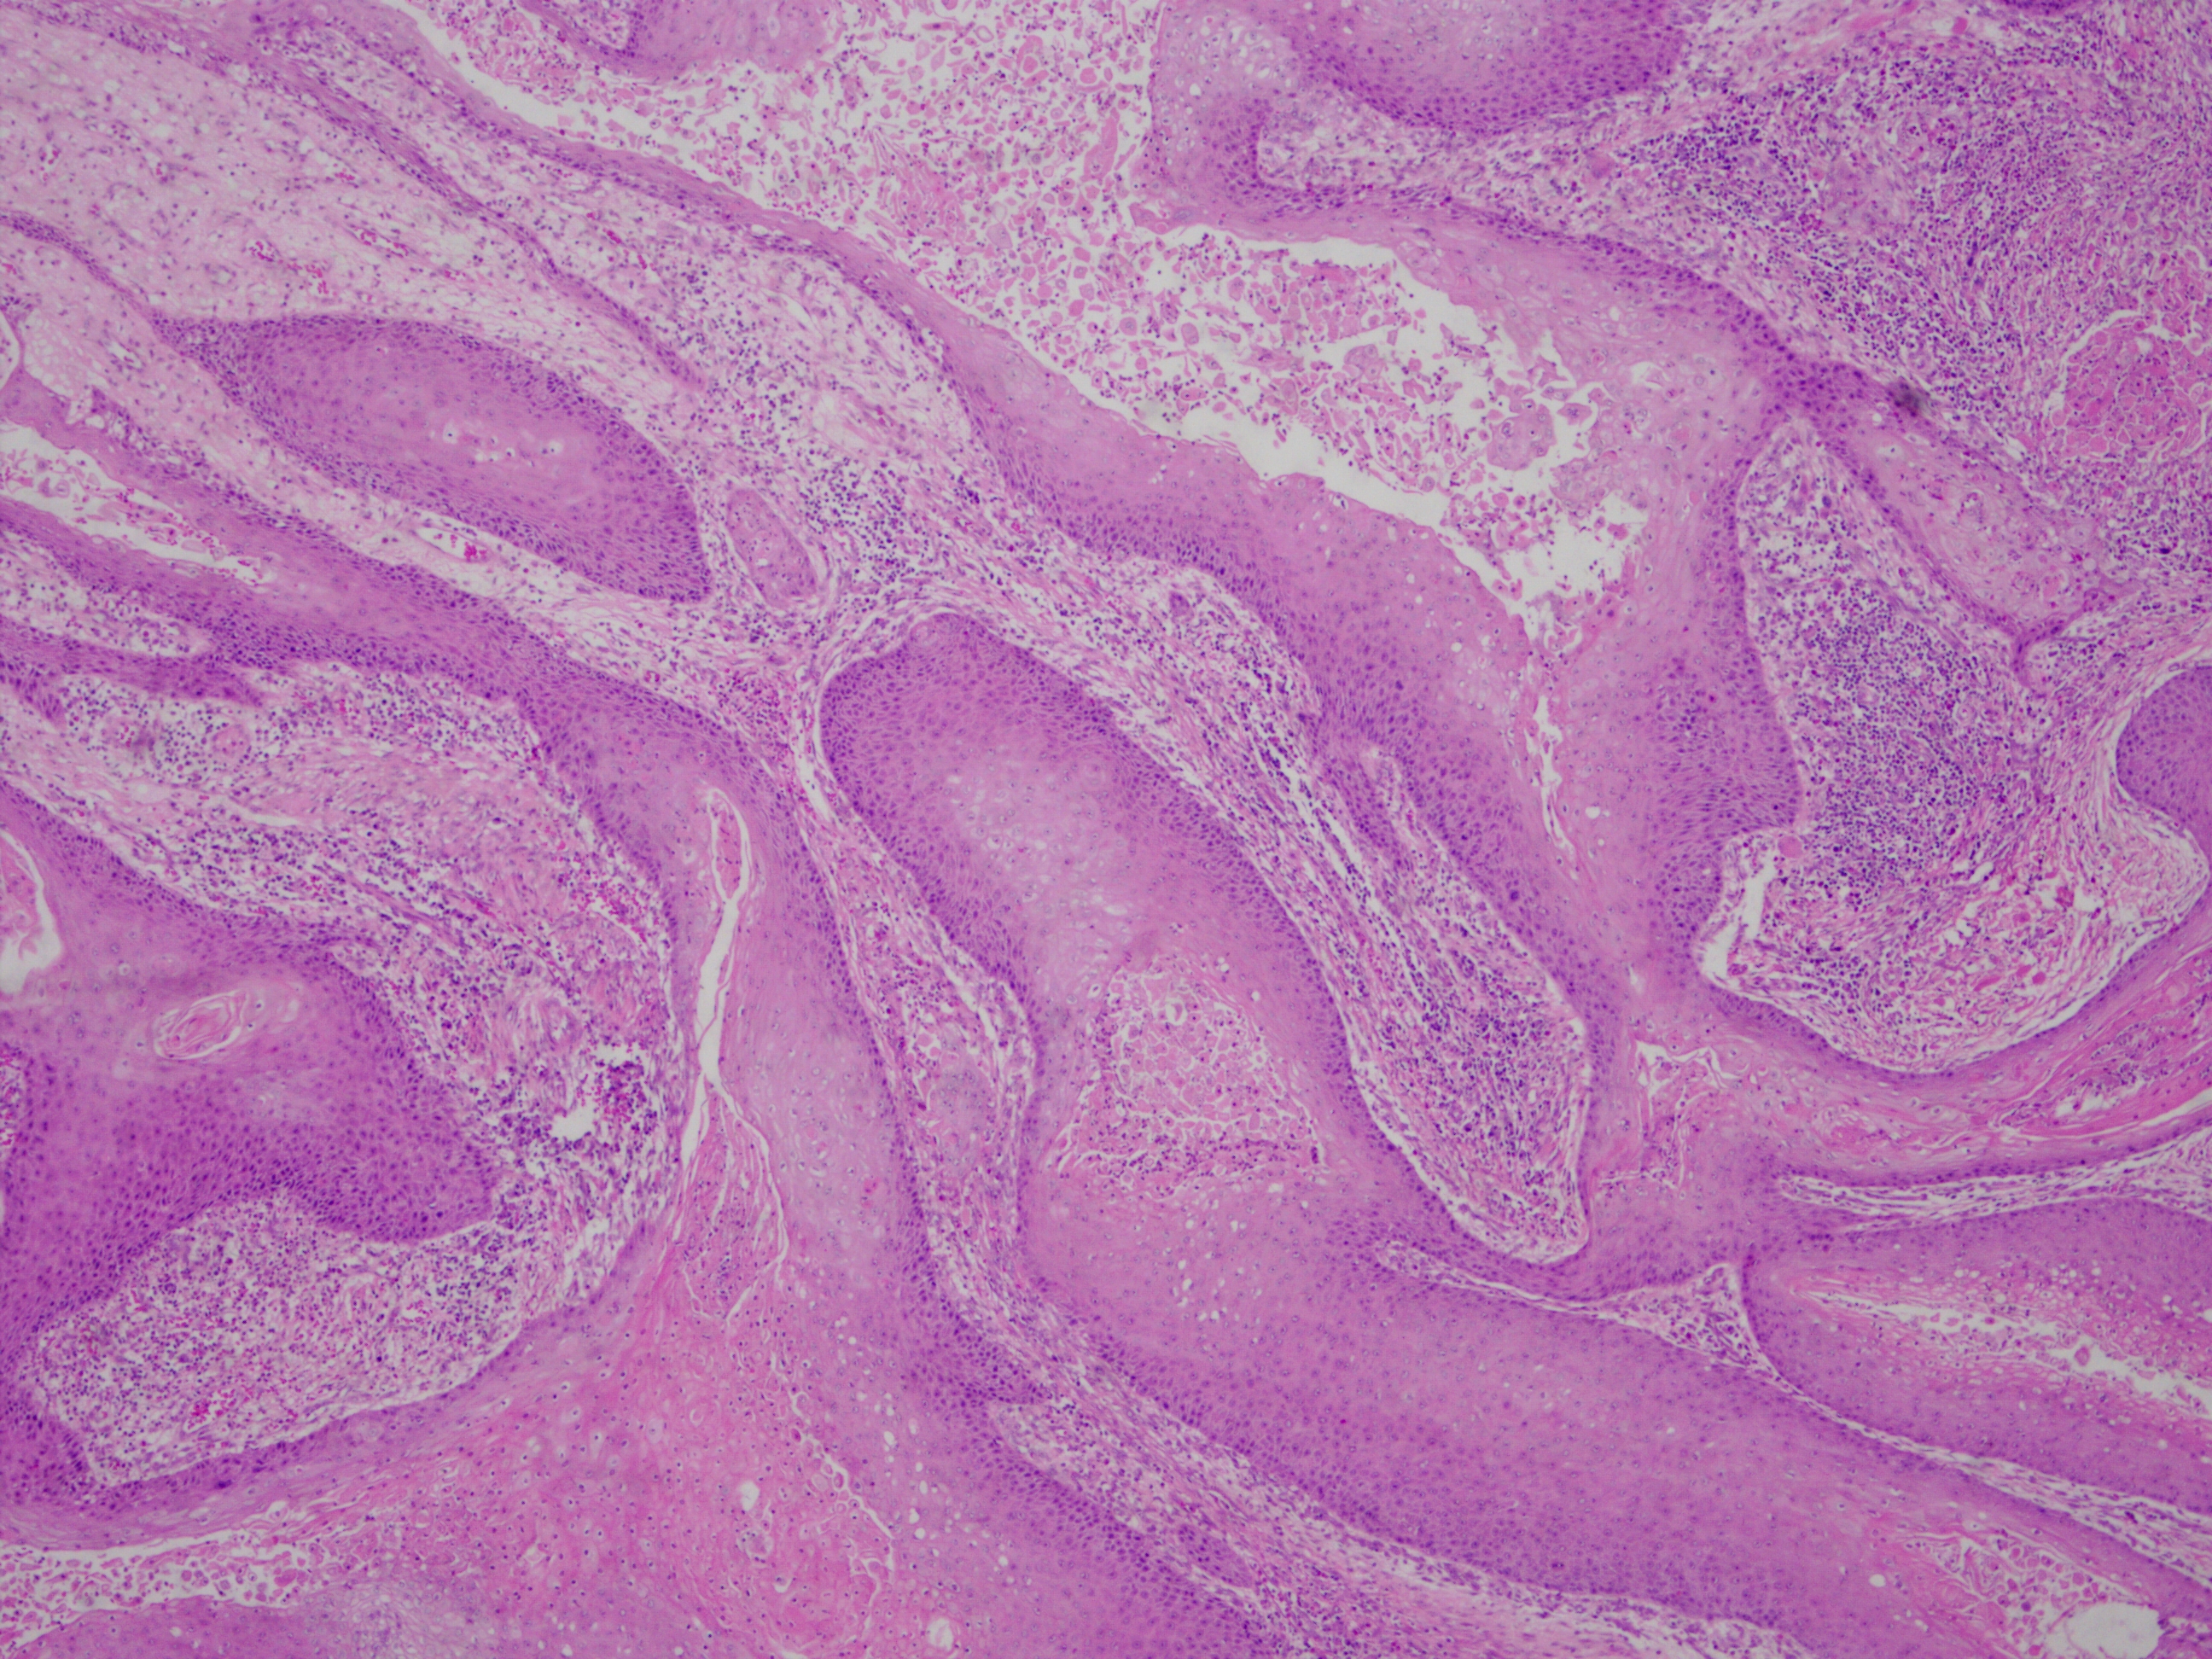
Image 1: H&E stain, 4x objective.
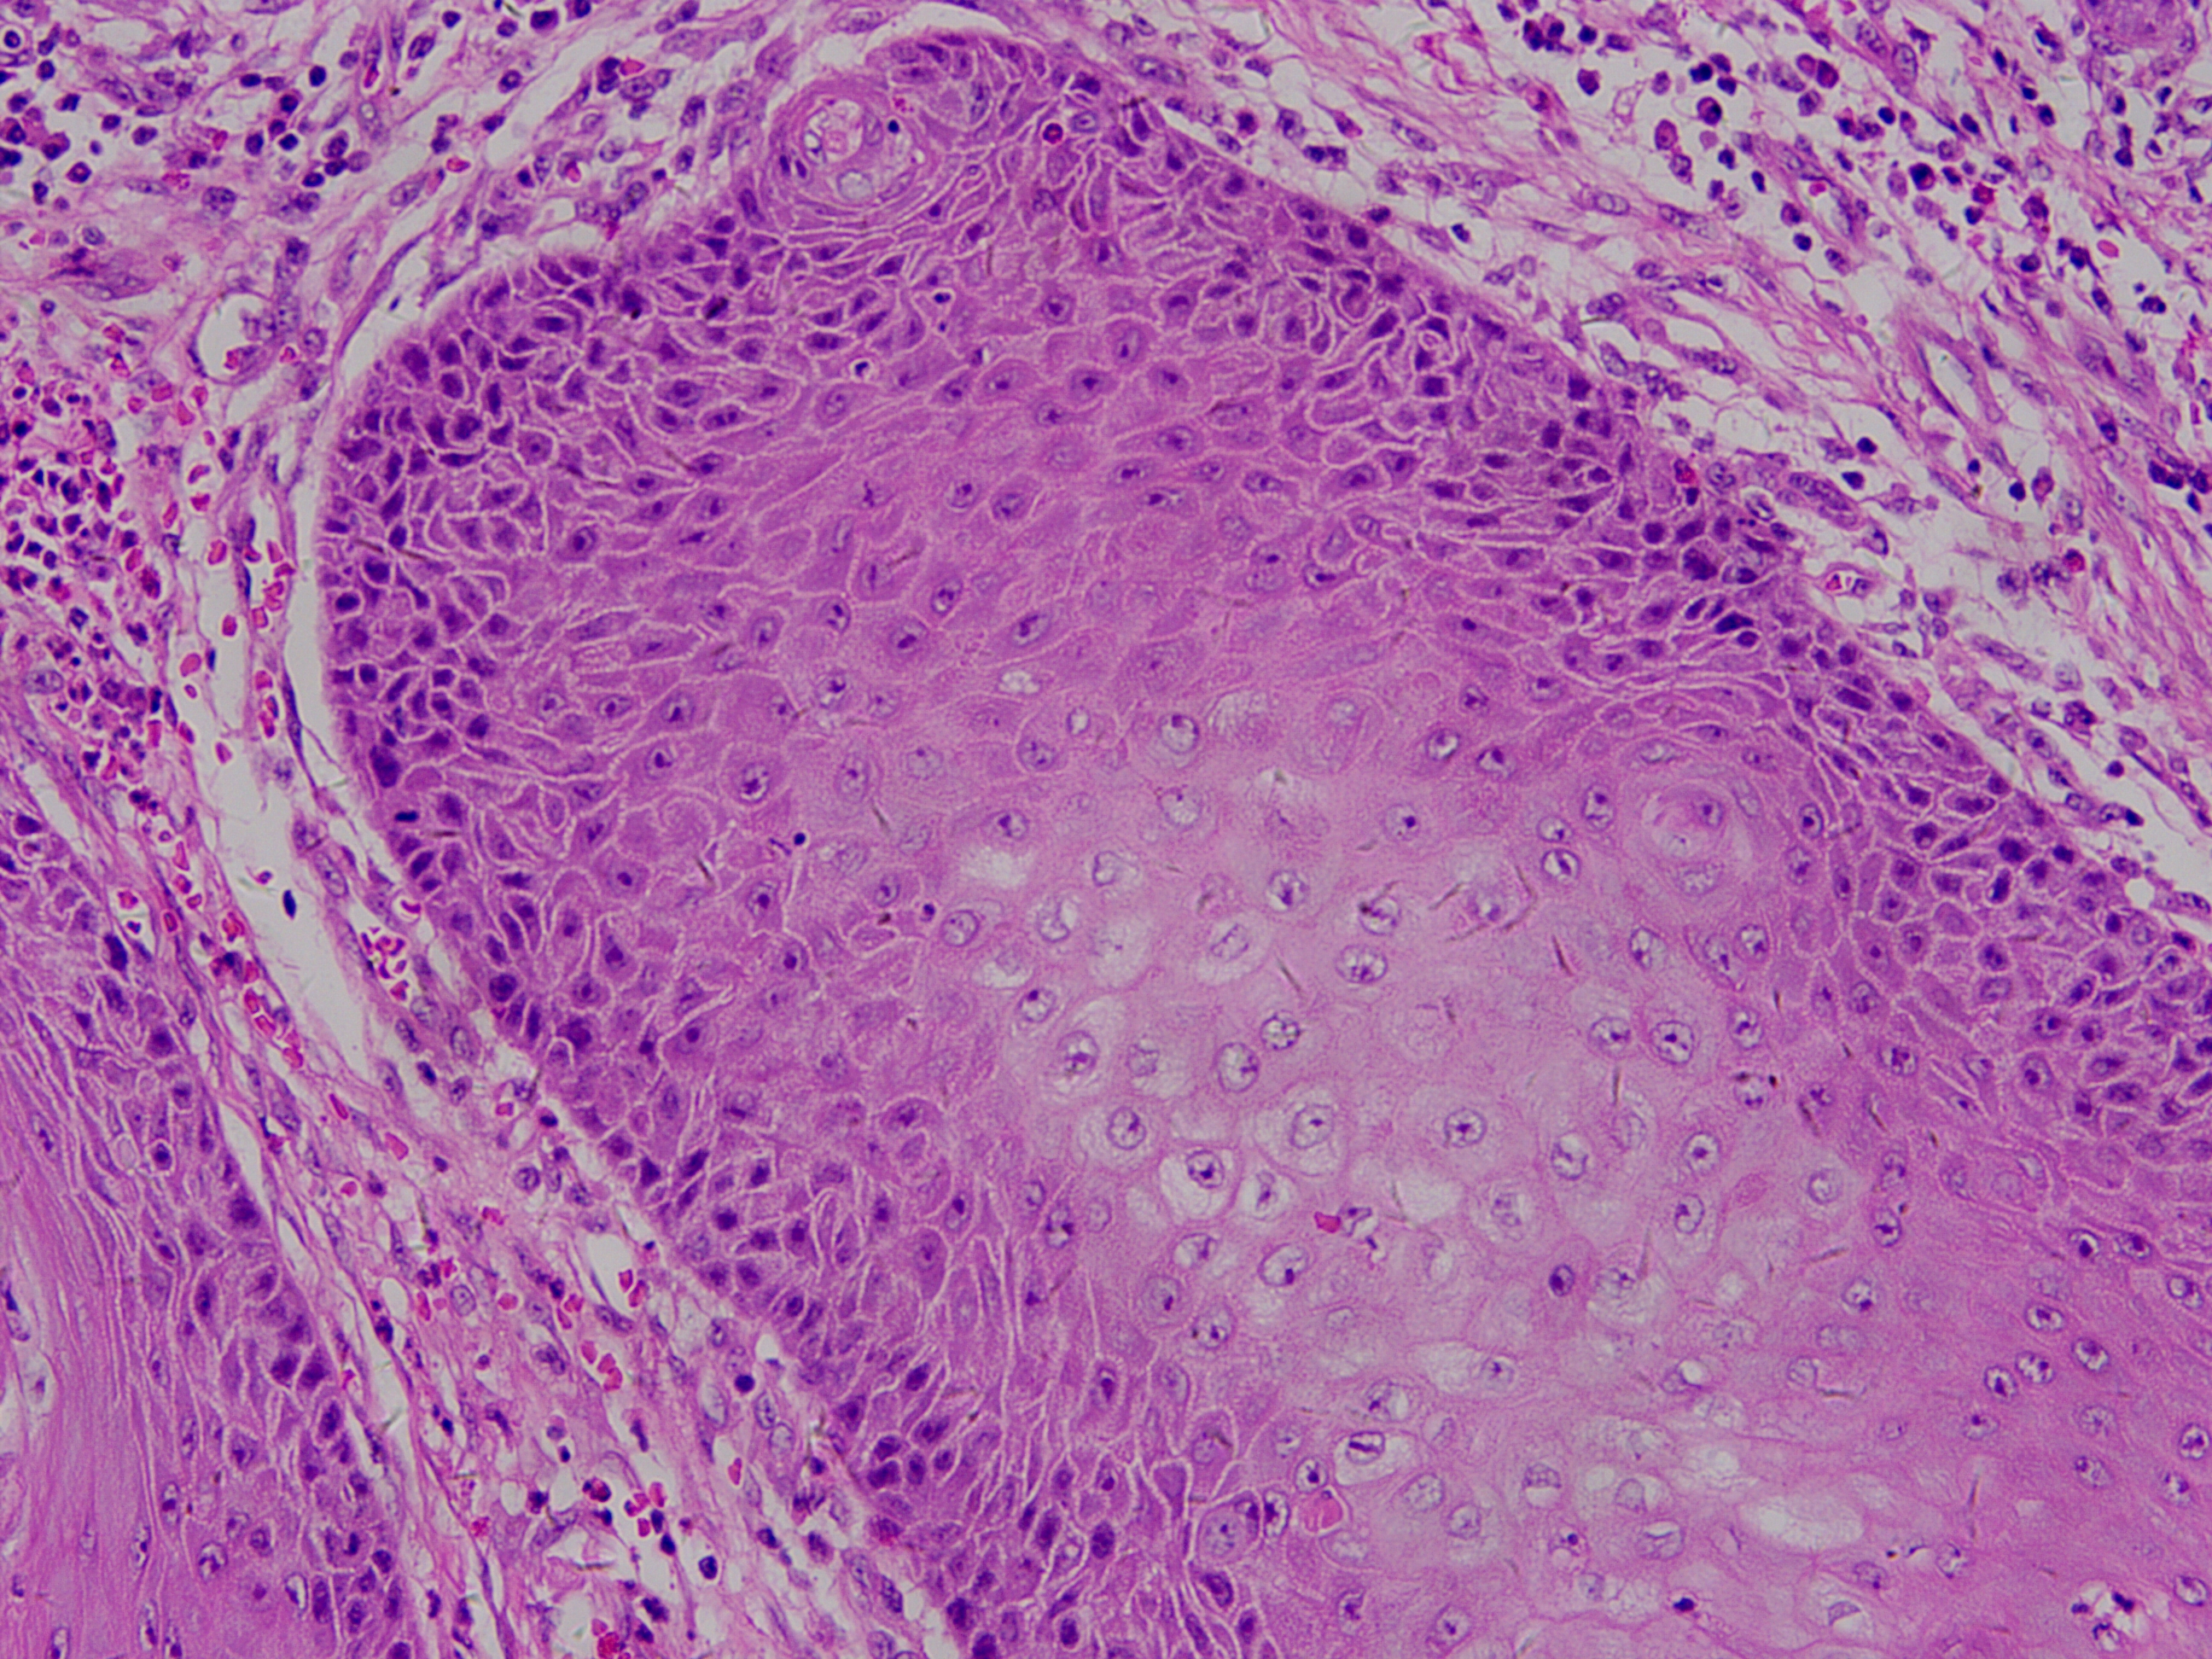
Image 2: H&E stain, 20x objective.
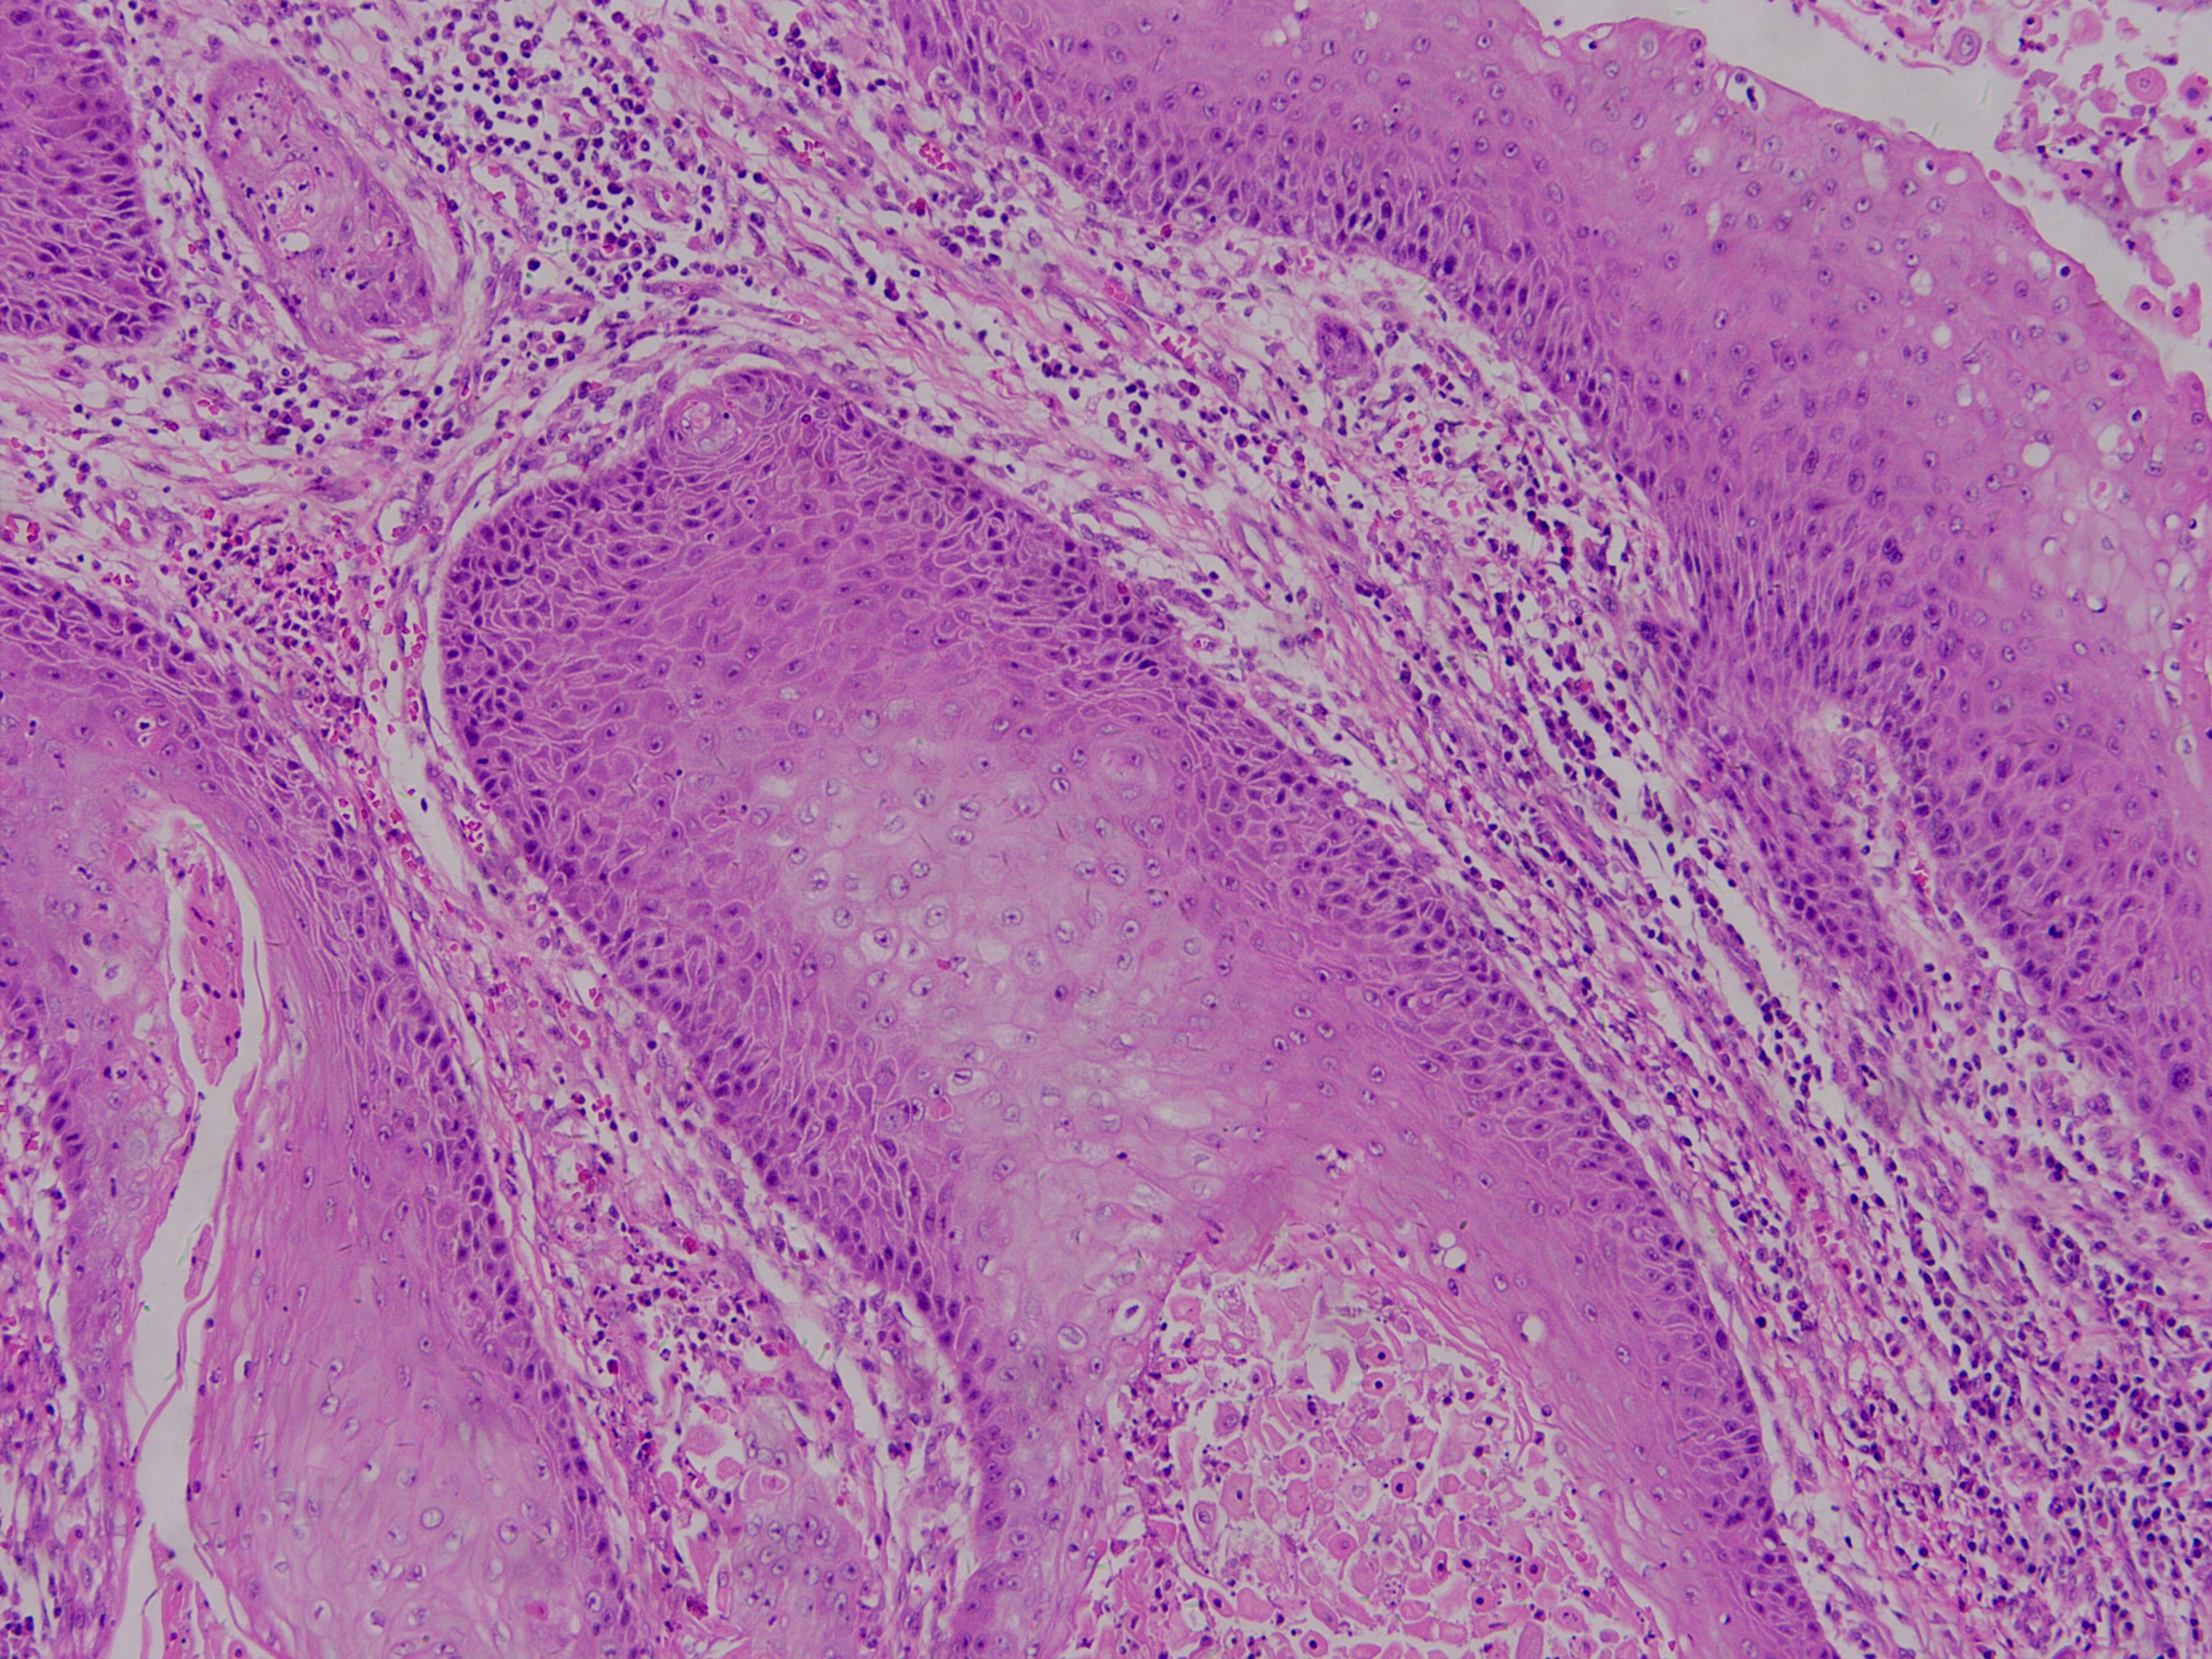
Image 3: H&E stain, 10x objective.
Histology of a lesion of the inner cheek (H&E). The pathologist photographed the center of the lesion.
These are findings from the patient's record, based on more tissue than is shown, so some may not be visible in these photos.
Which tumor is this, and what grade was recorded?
Well differentiated squamous cell carcinoma of the inner cheek.
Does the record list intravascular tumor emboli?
No.
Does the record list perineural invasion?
No, none was recorded.
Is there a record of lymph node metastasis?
No, none was recorded.
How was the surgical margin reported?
Negative.